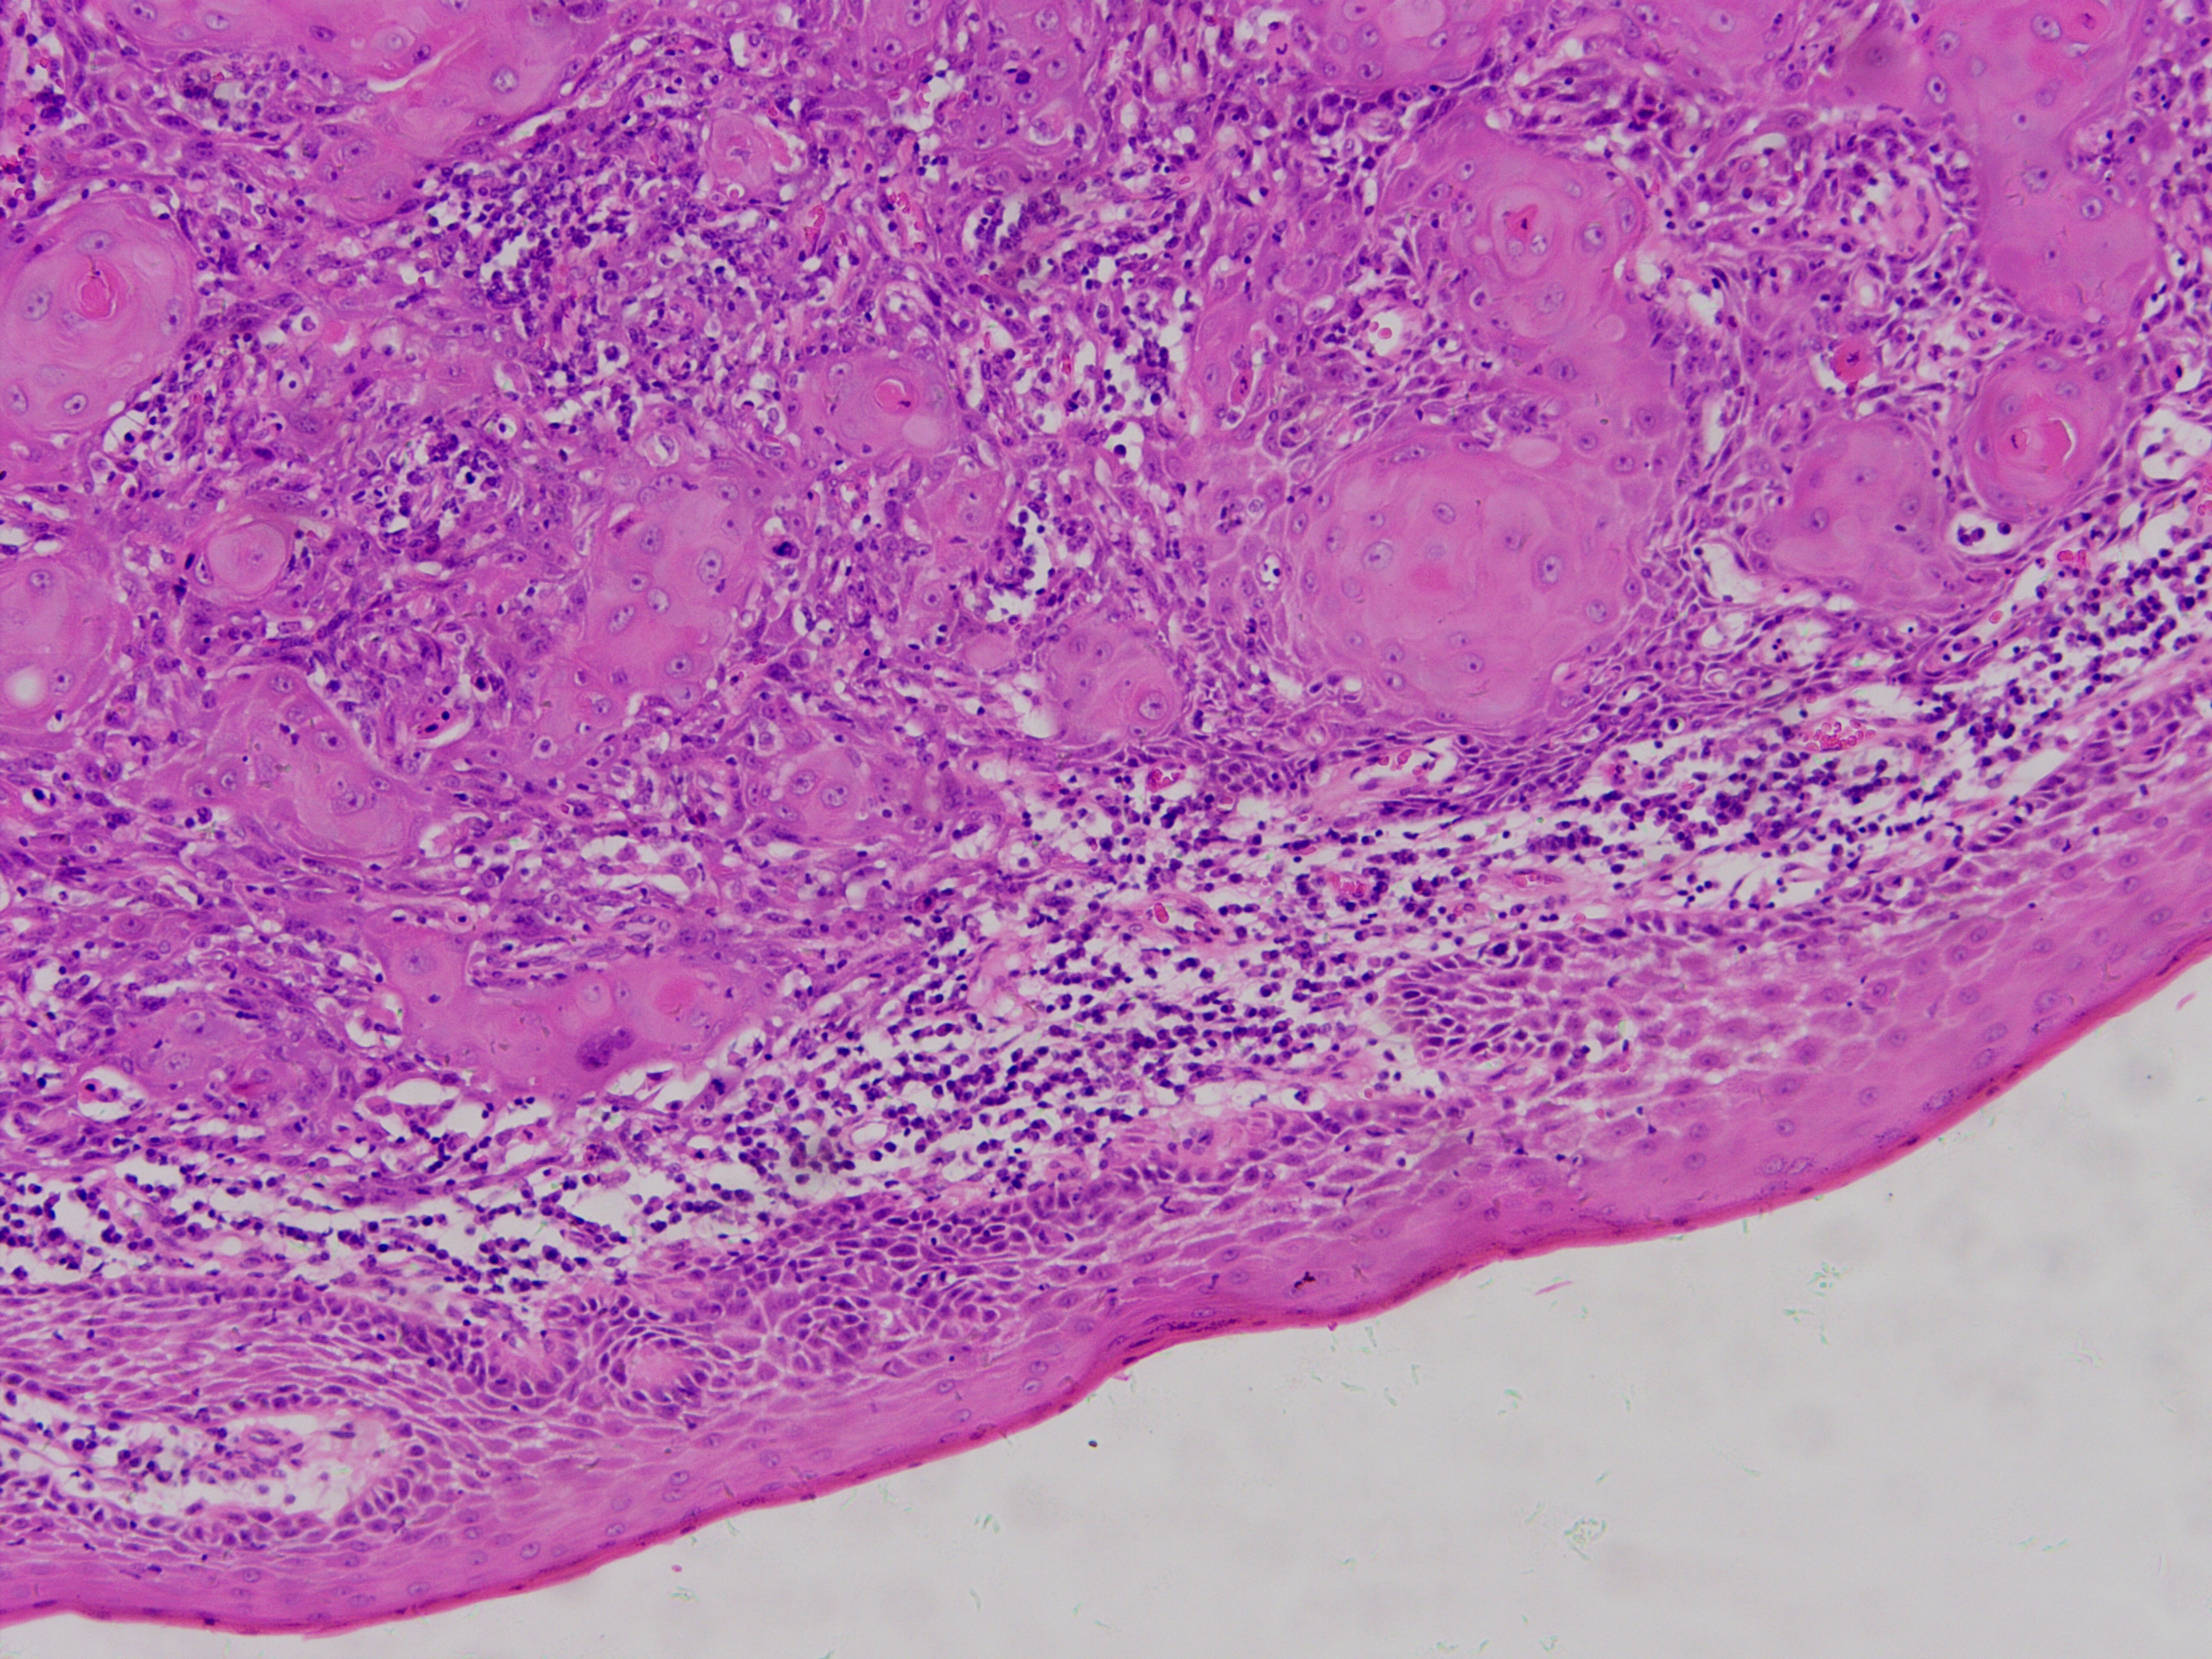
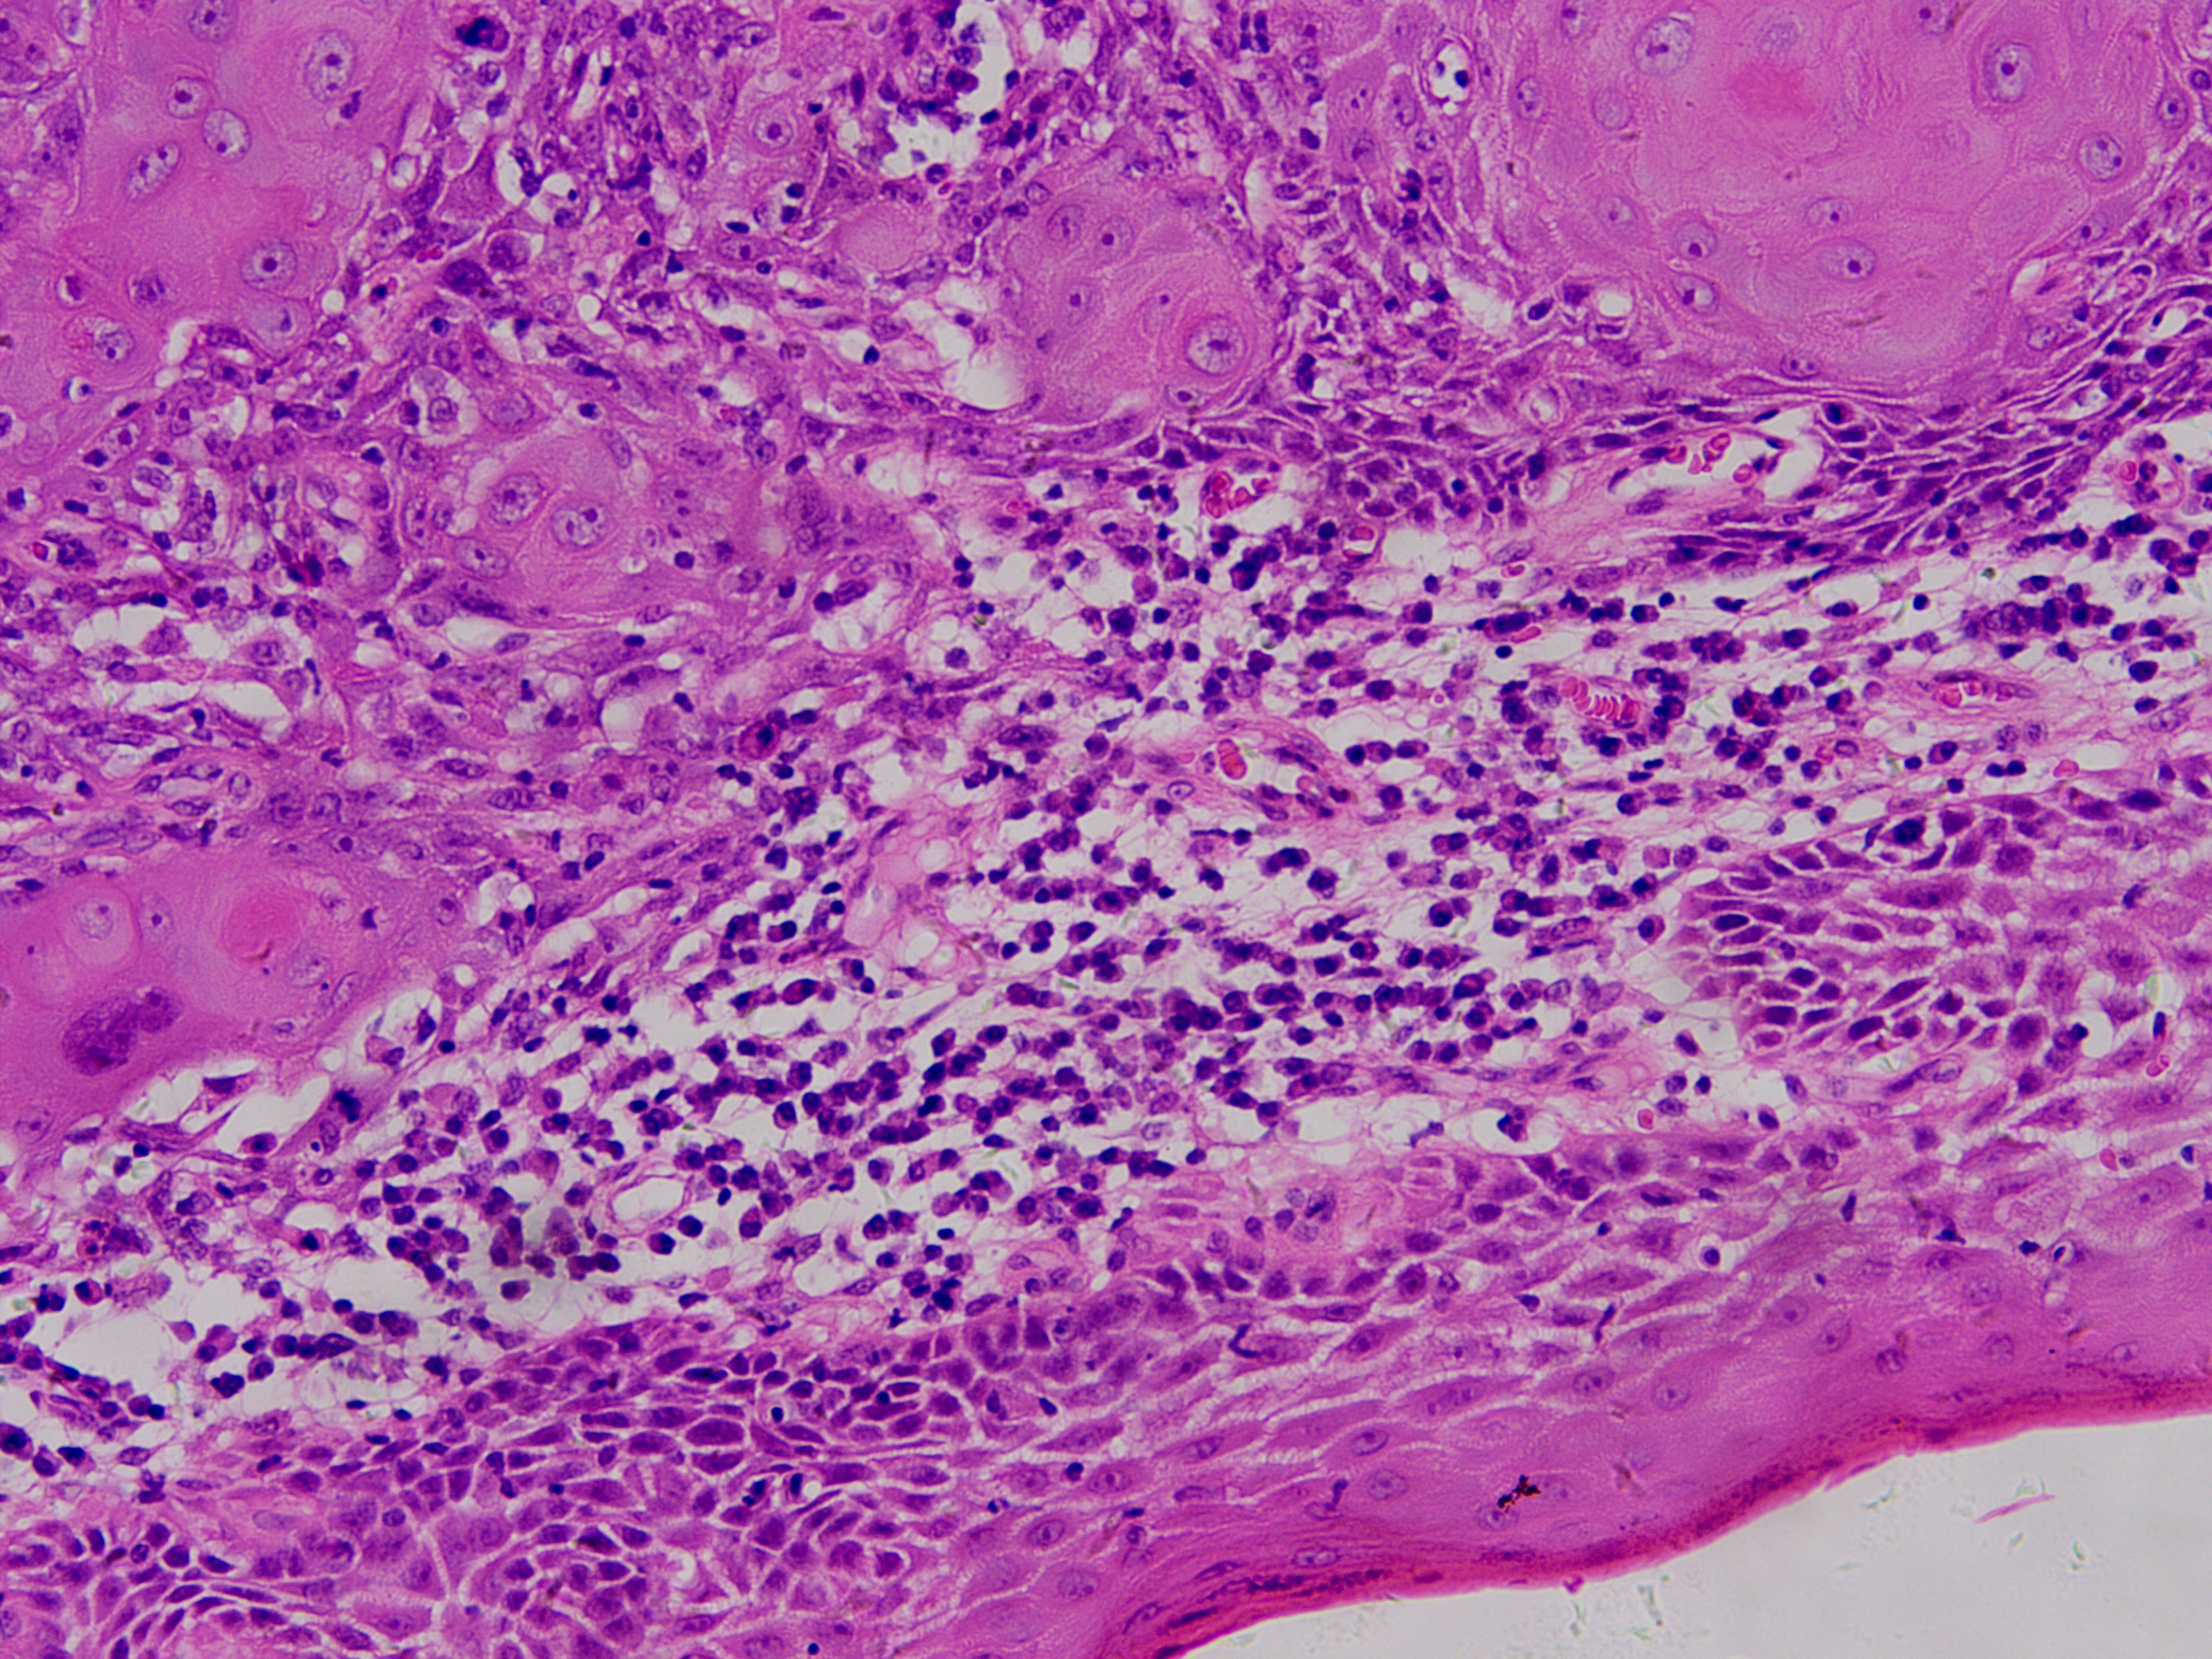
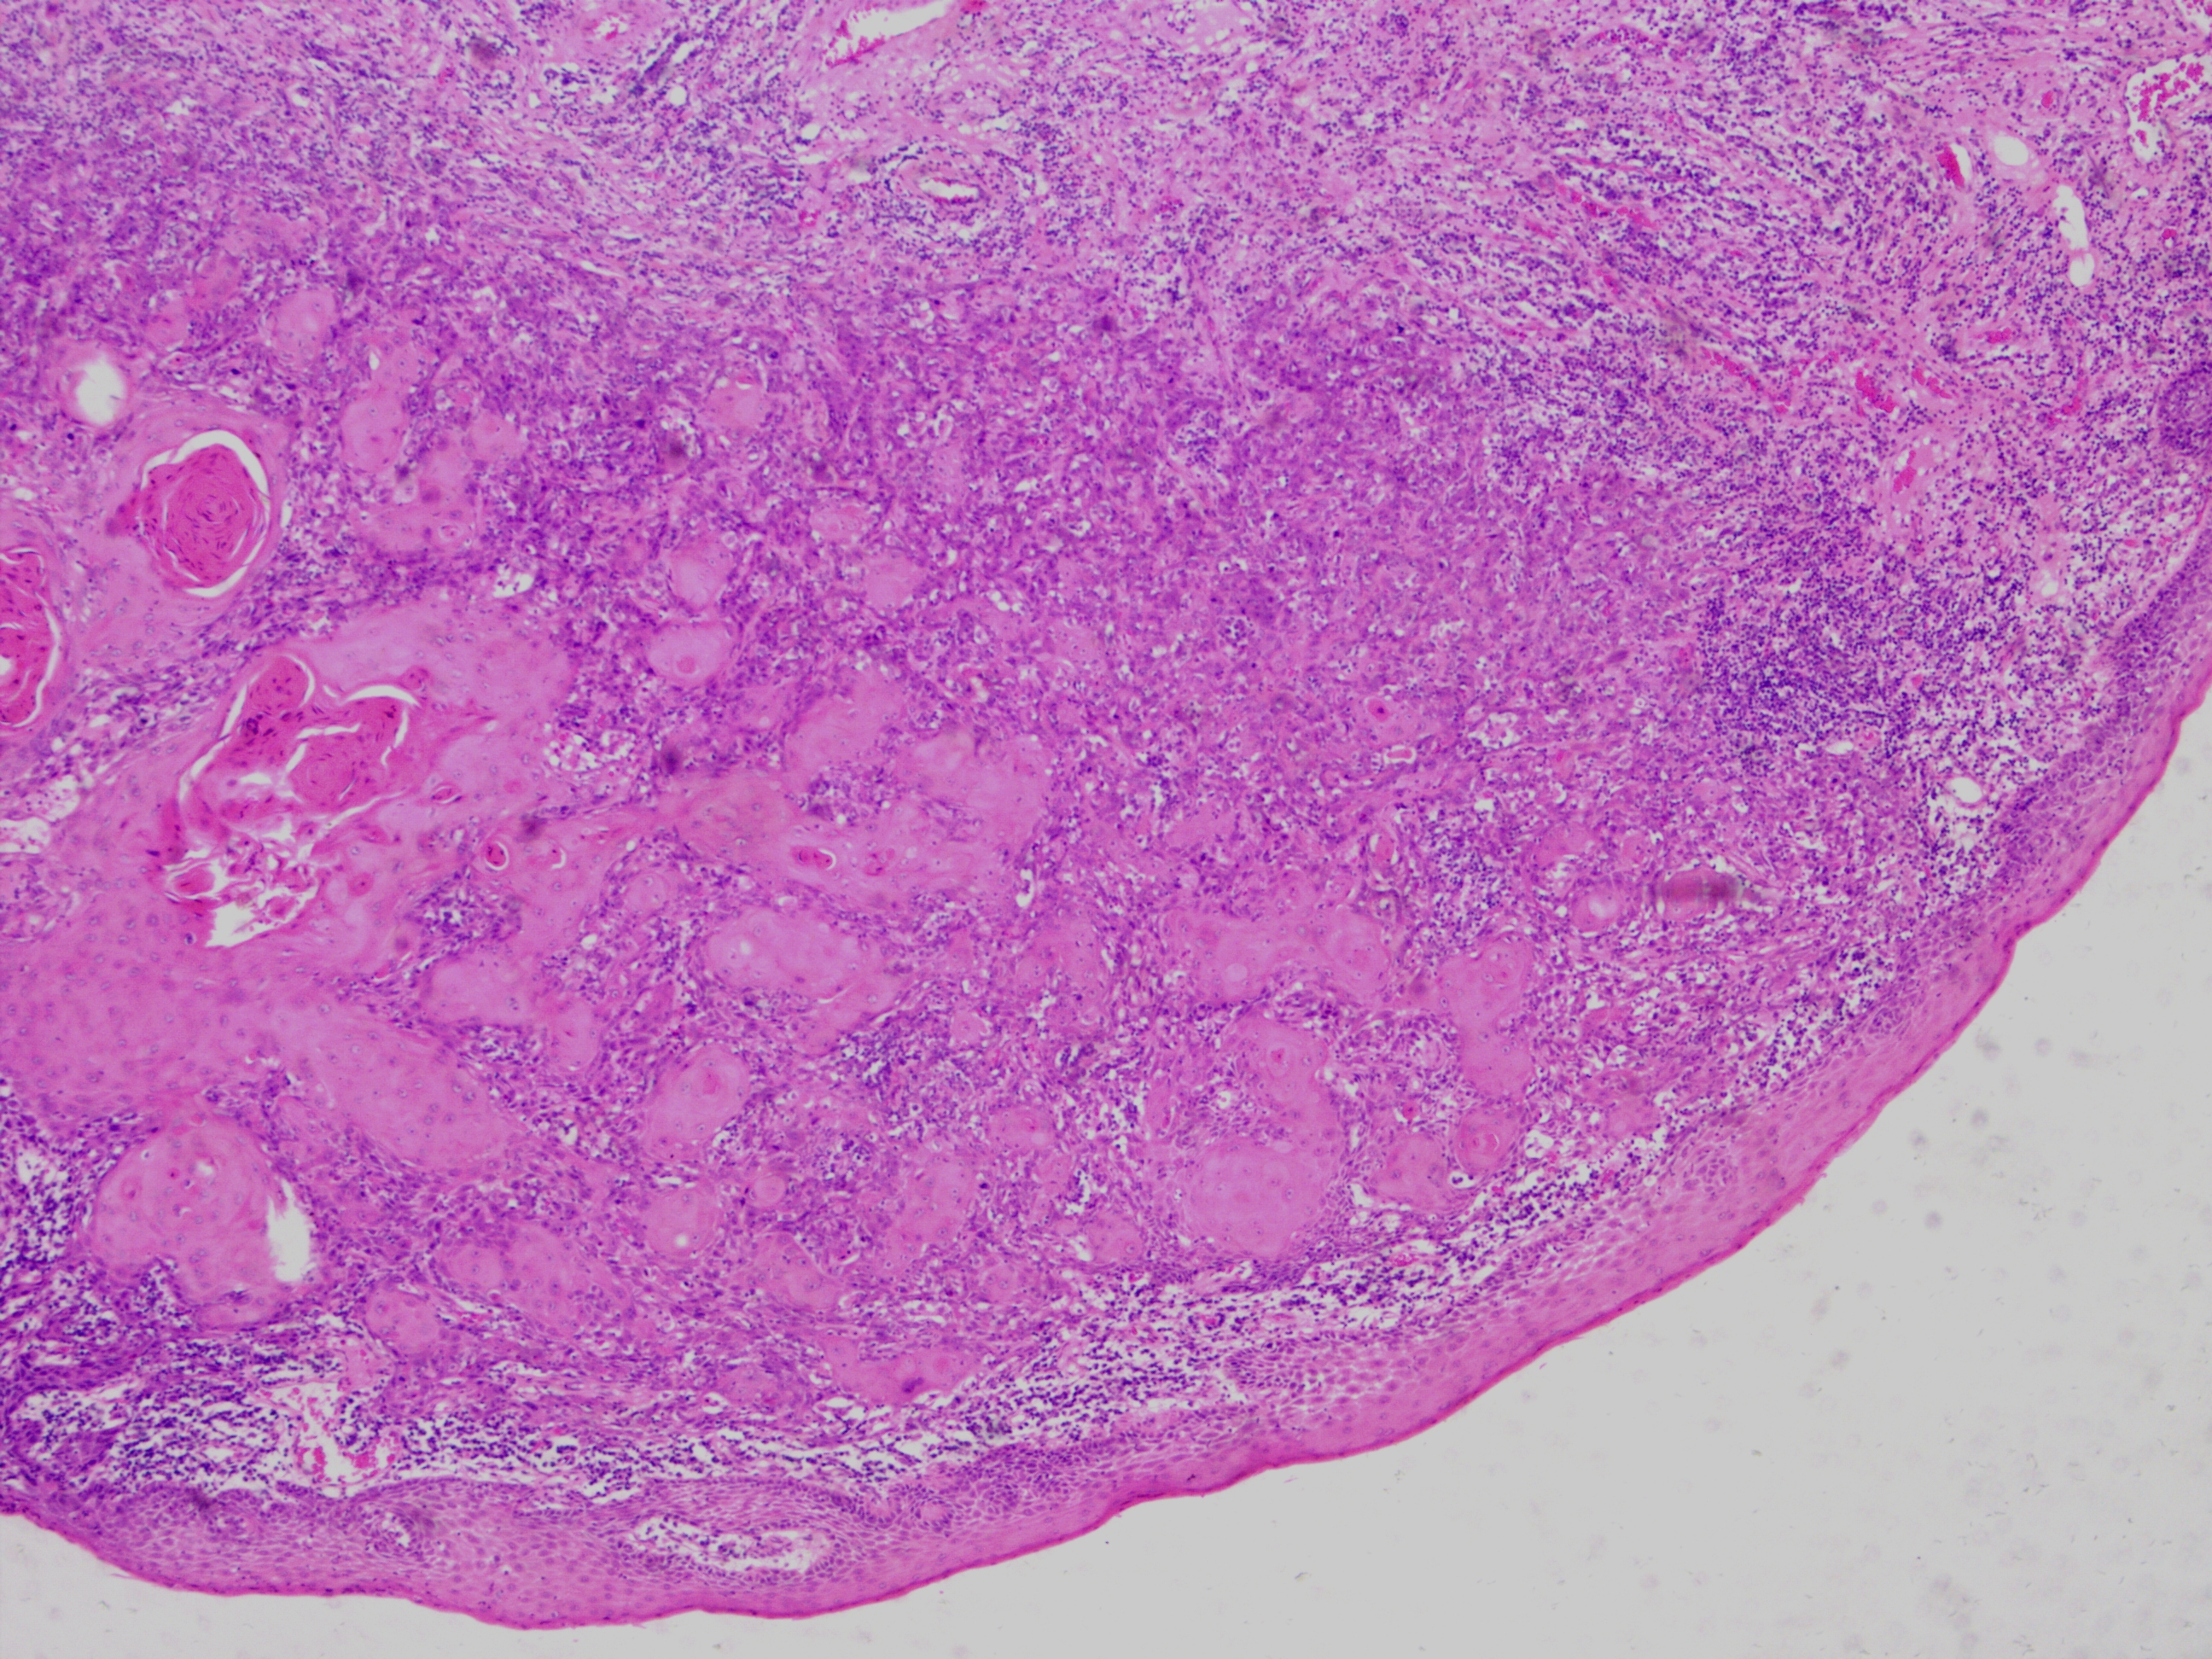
Paraffin section from the tongue, H&E: three microscope photos from the tumor at ×100, ×200 and ×40, in that order.
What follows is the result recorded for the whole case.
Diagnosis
Squamous cell carcinoma (SCC), moderately differentiated.